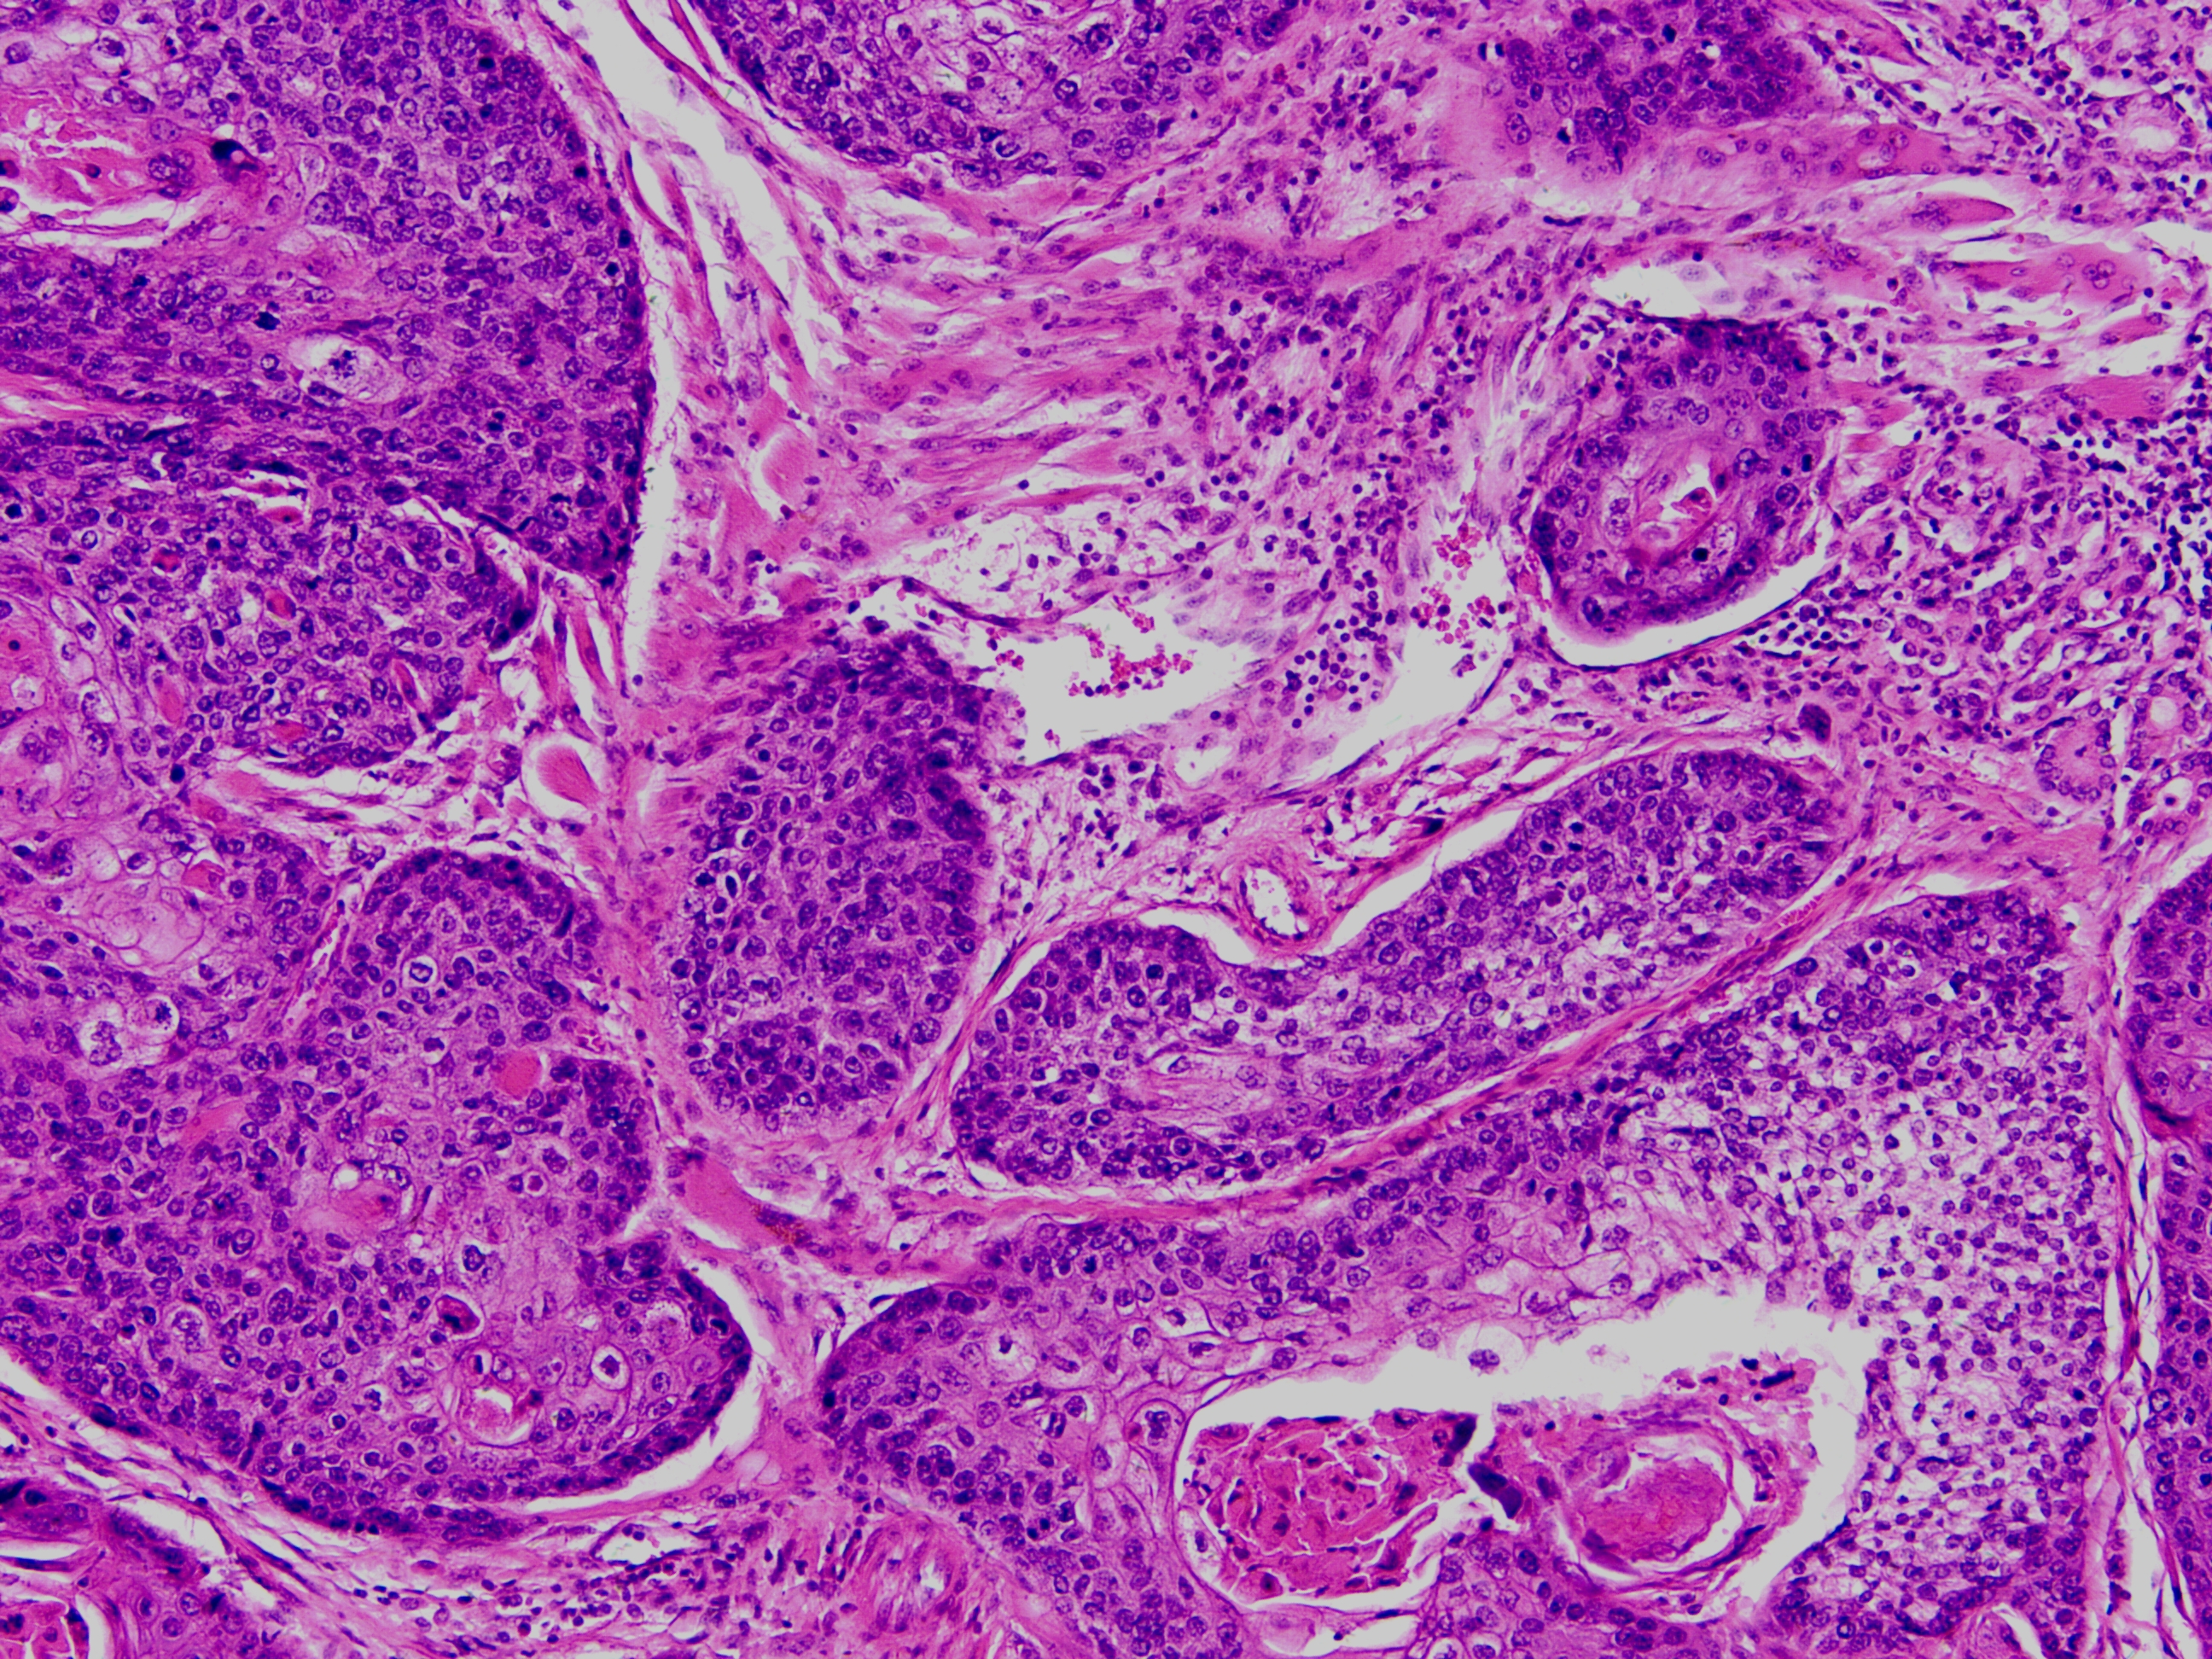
(H&E, total magnification 100×)
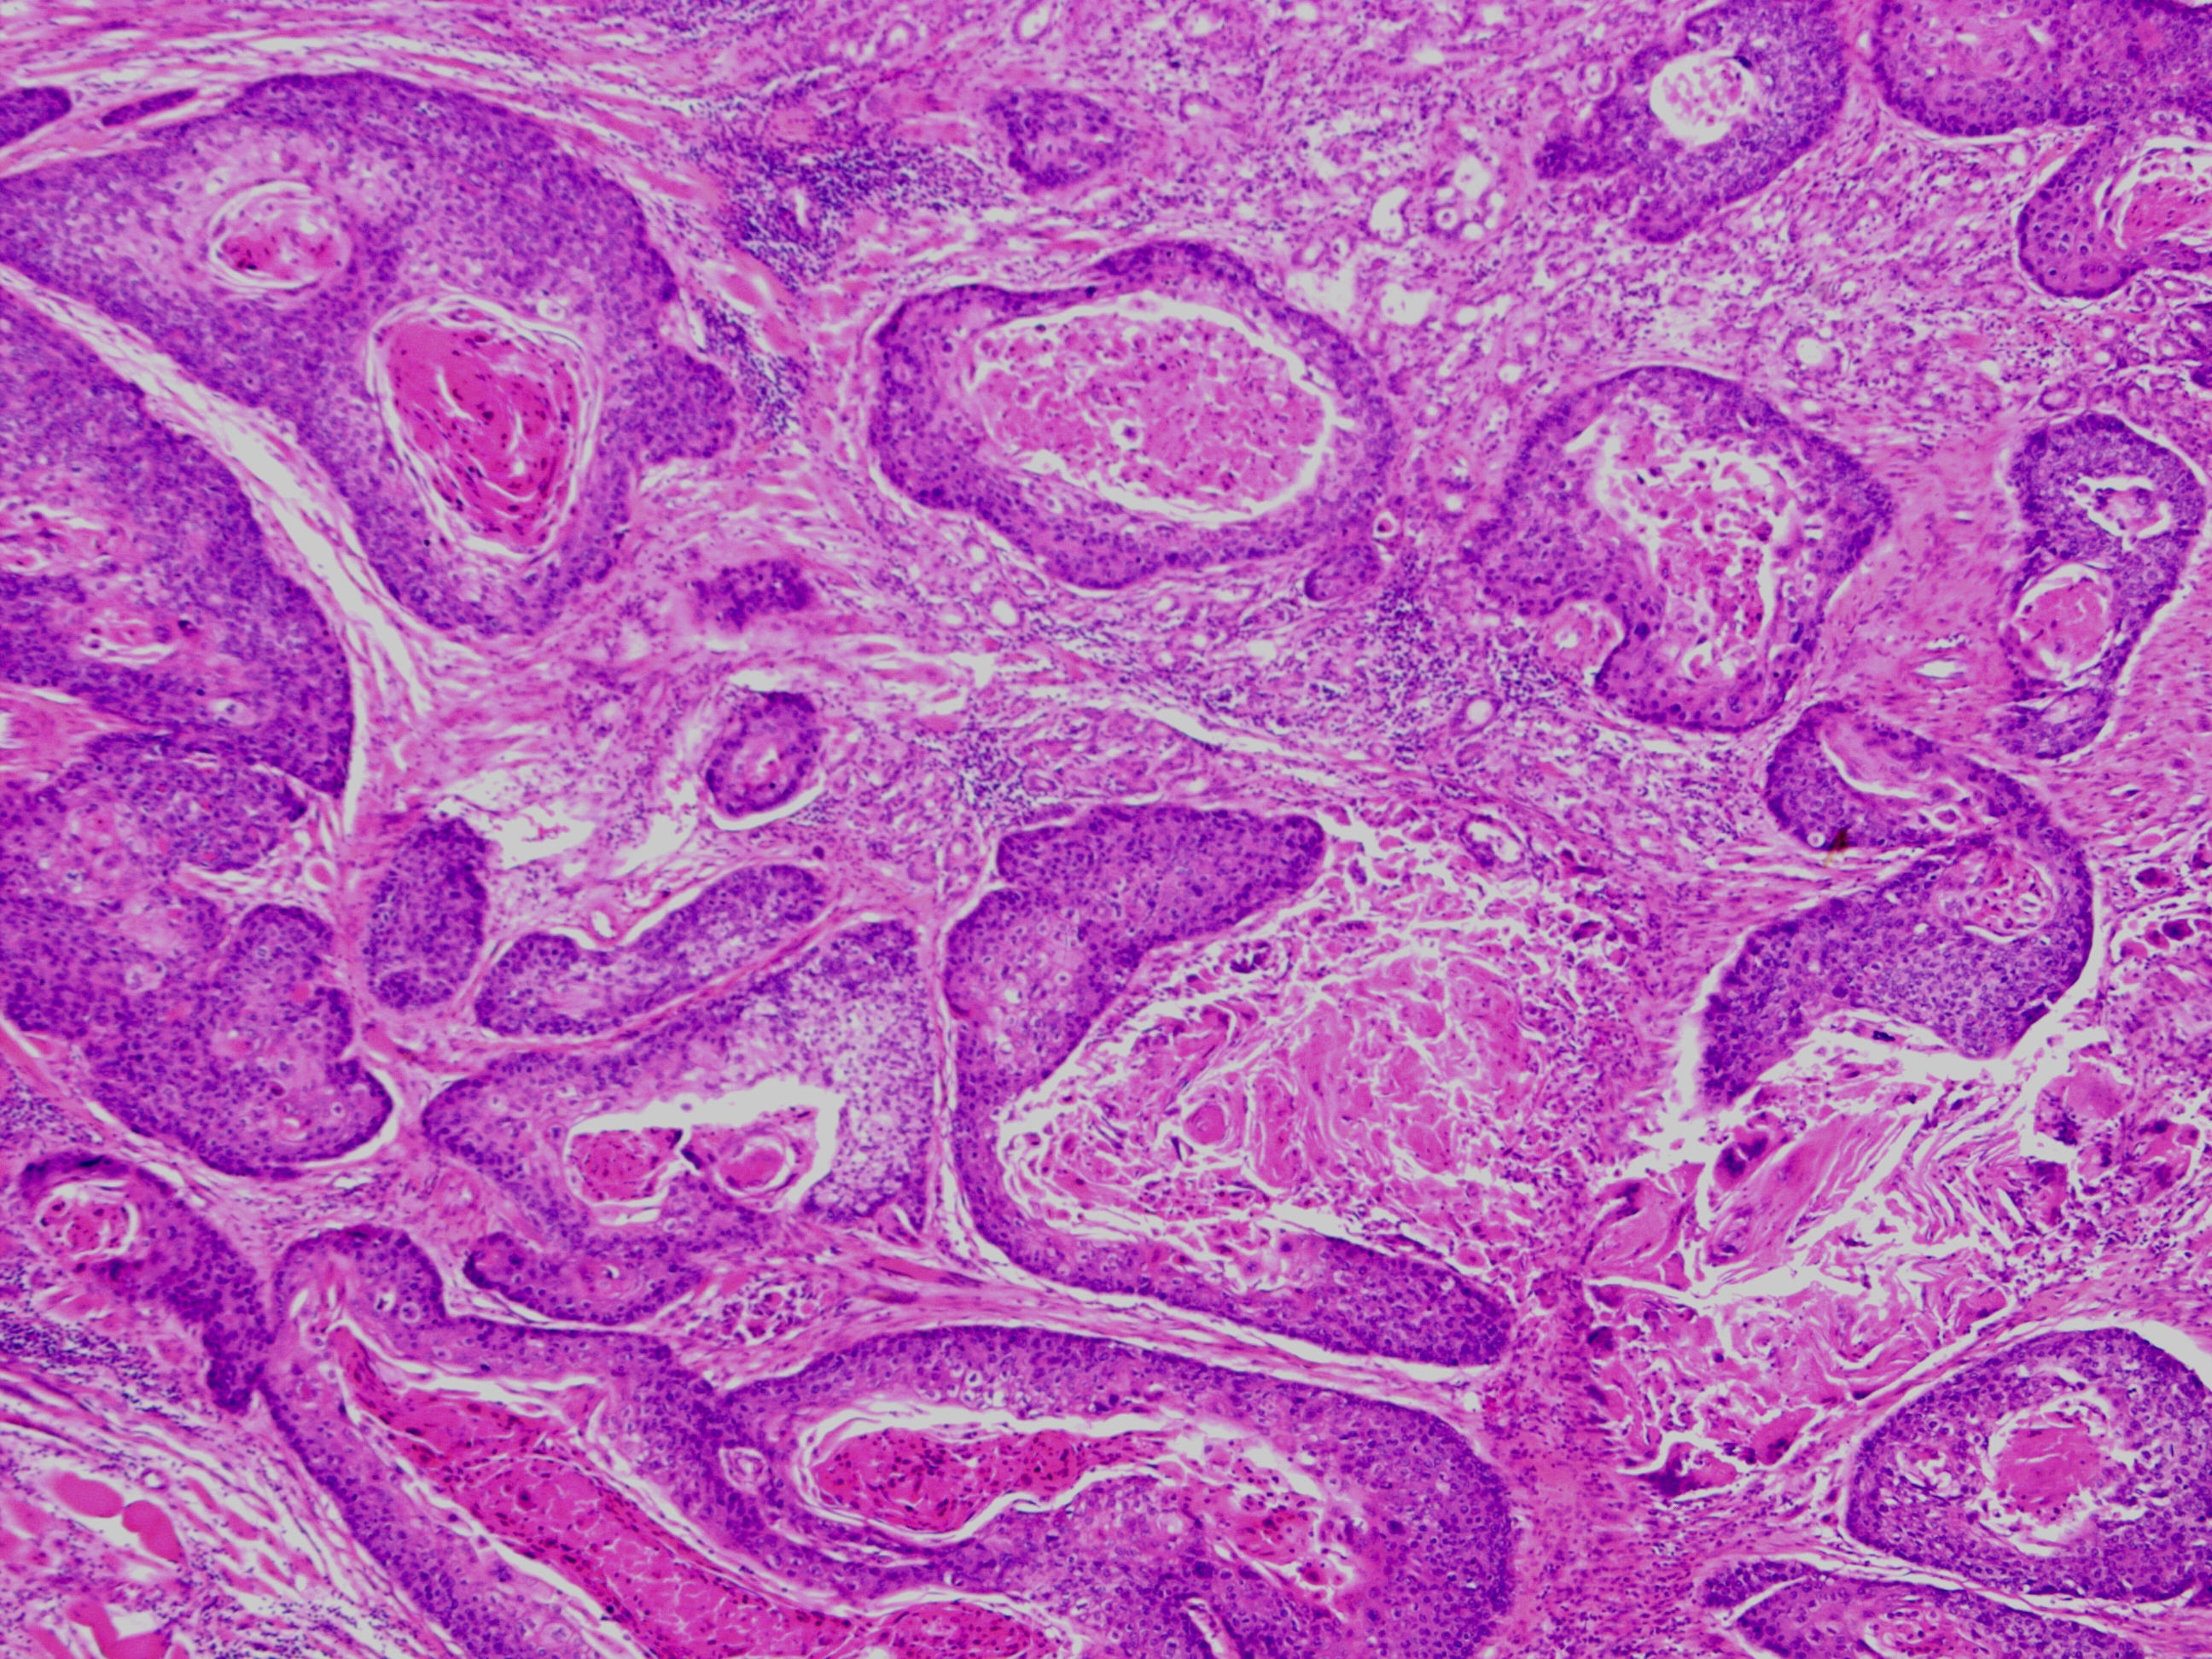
(H&E, total magnification 40×)
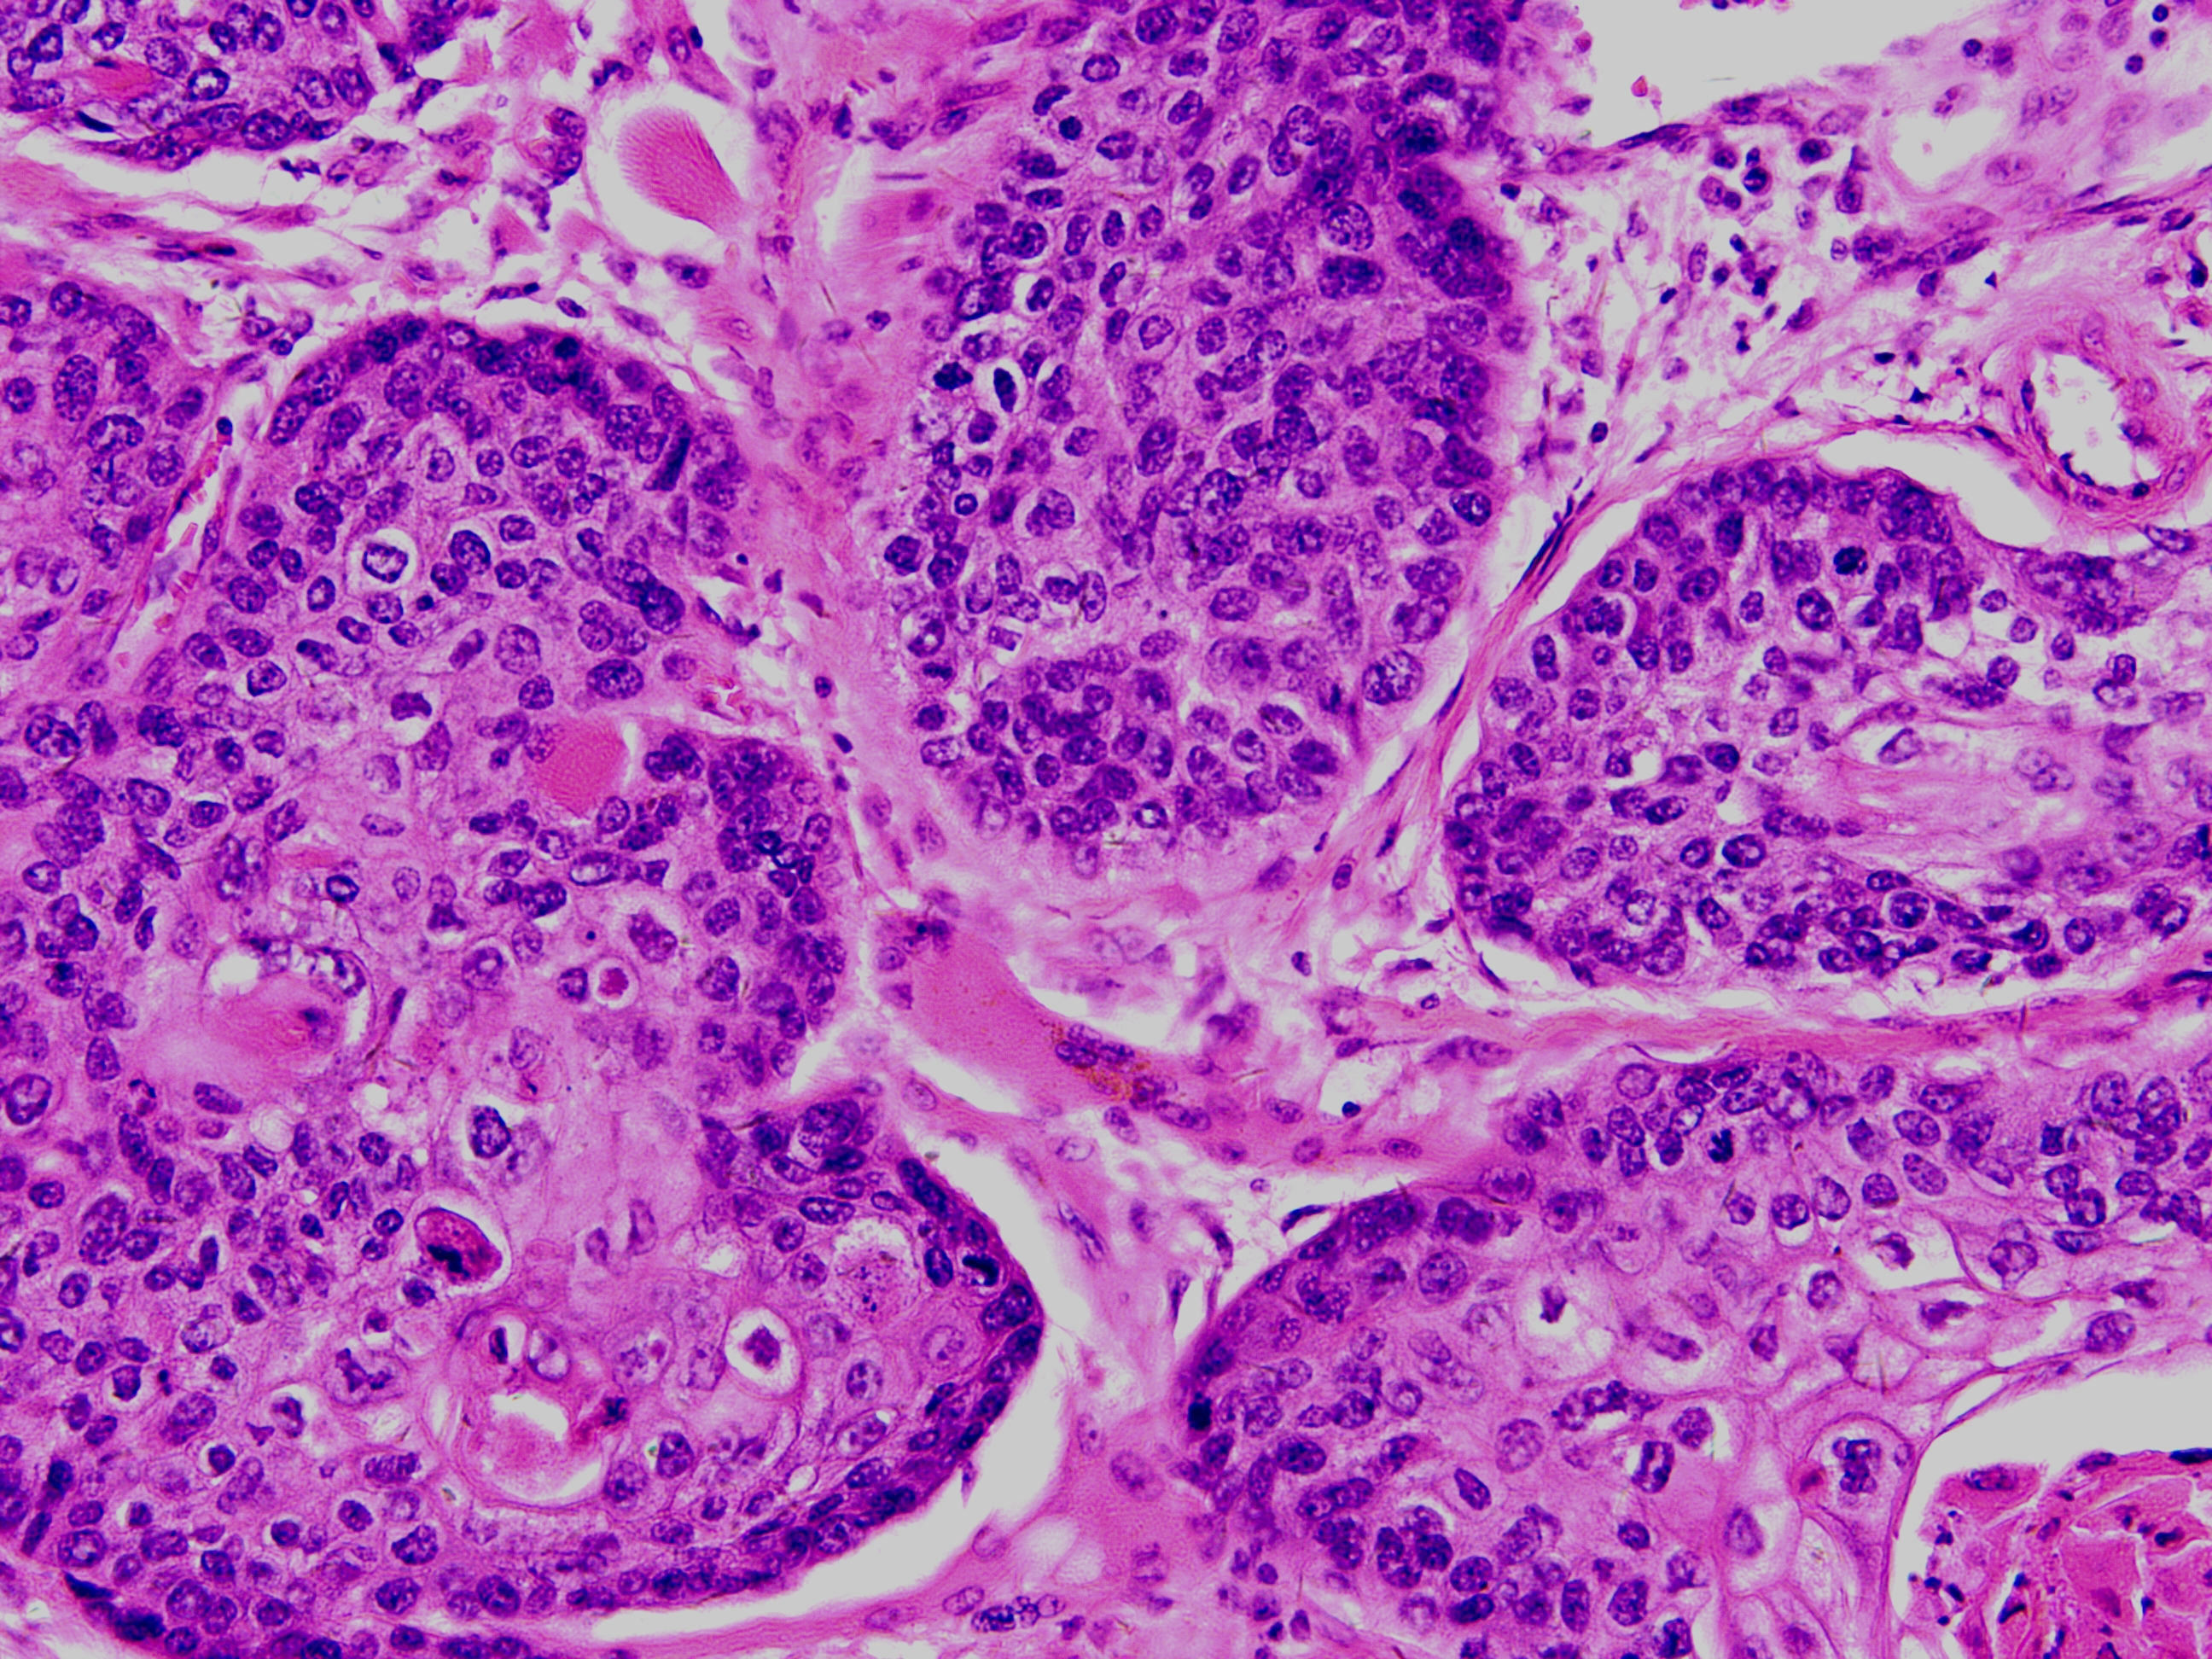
(H&E, total magnification 200×)
H&E-stained tissue from a patient who had surgery for a lesion of the tongue. The photos show the core of the tumor.
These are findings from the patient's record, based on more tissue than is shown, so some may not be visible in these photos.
Pathology gave a diagnosis of squamous cell carcinoma (SCC), moderately differentiated. The record notes perineural invasion and regional lymph node metastasis. The record shows no intravascular tumor emboli. The resection margin was clear of tumor.